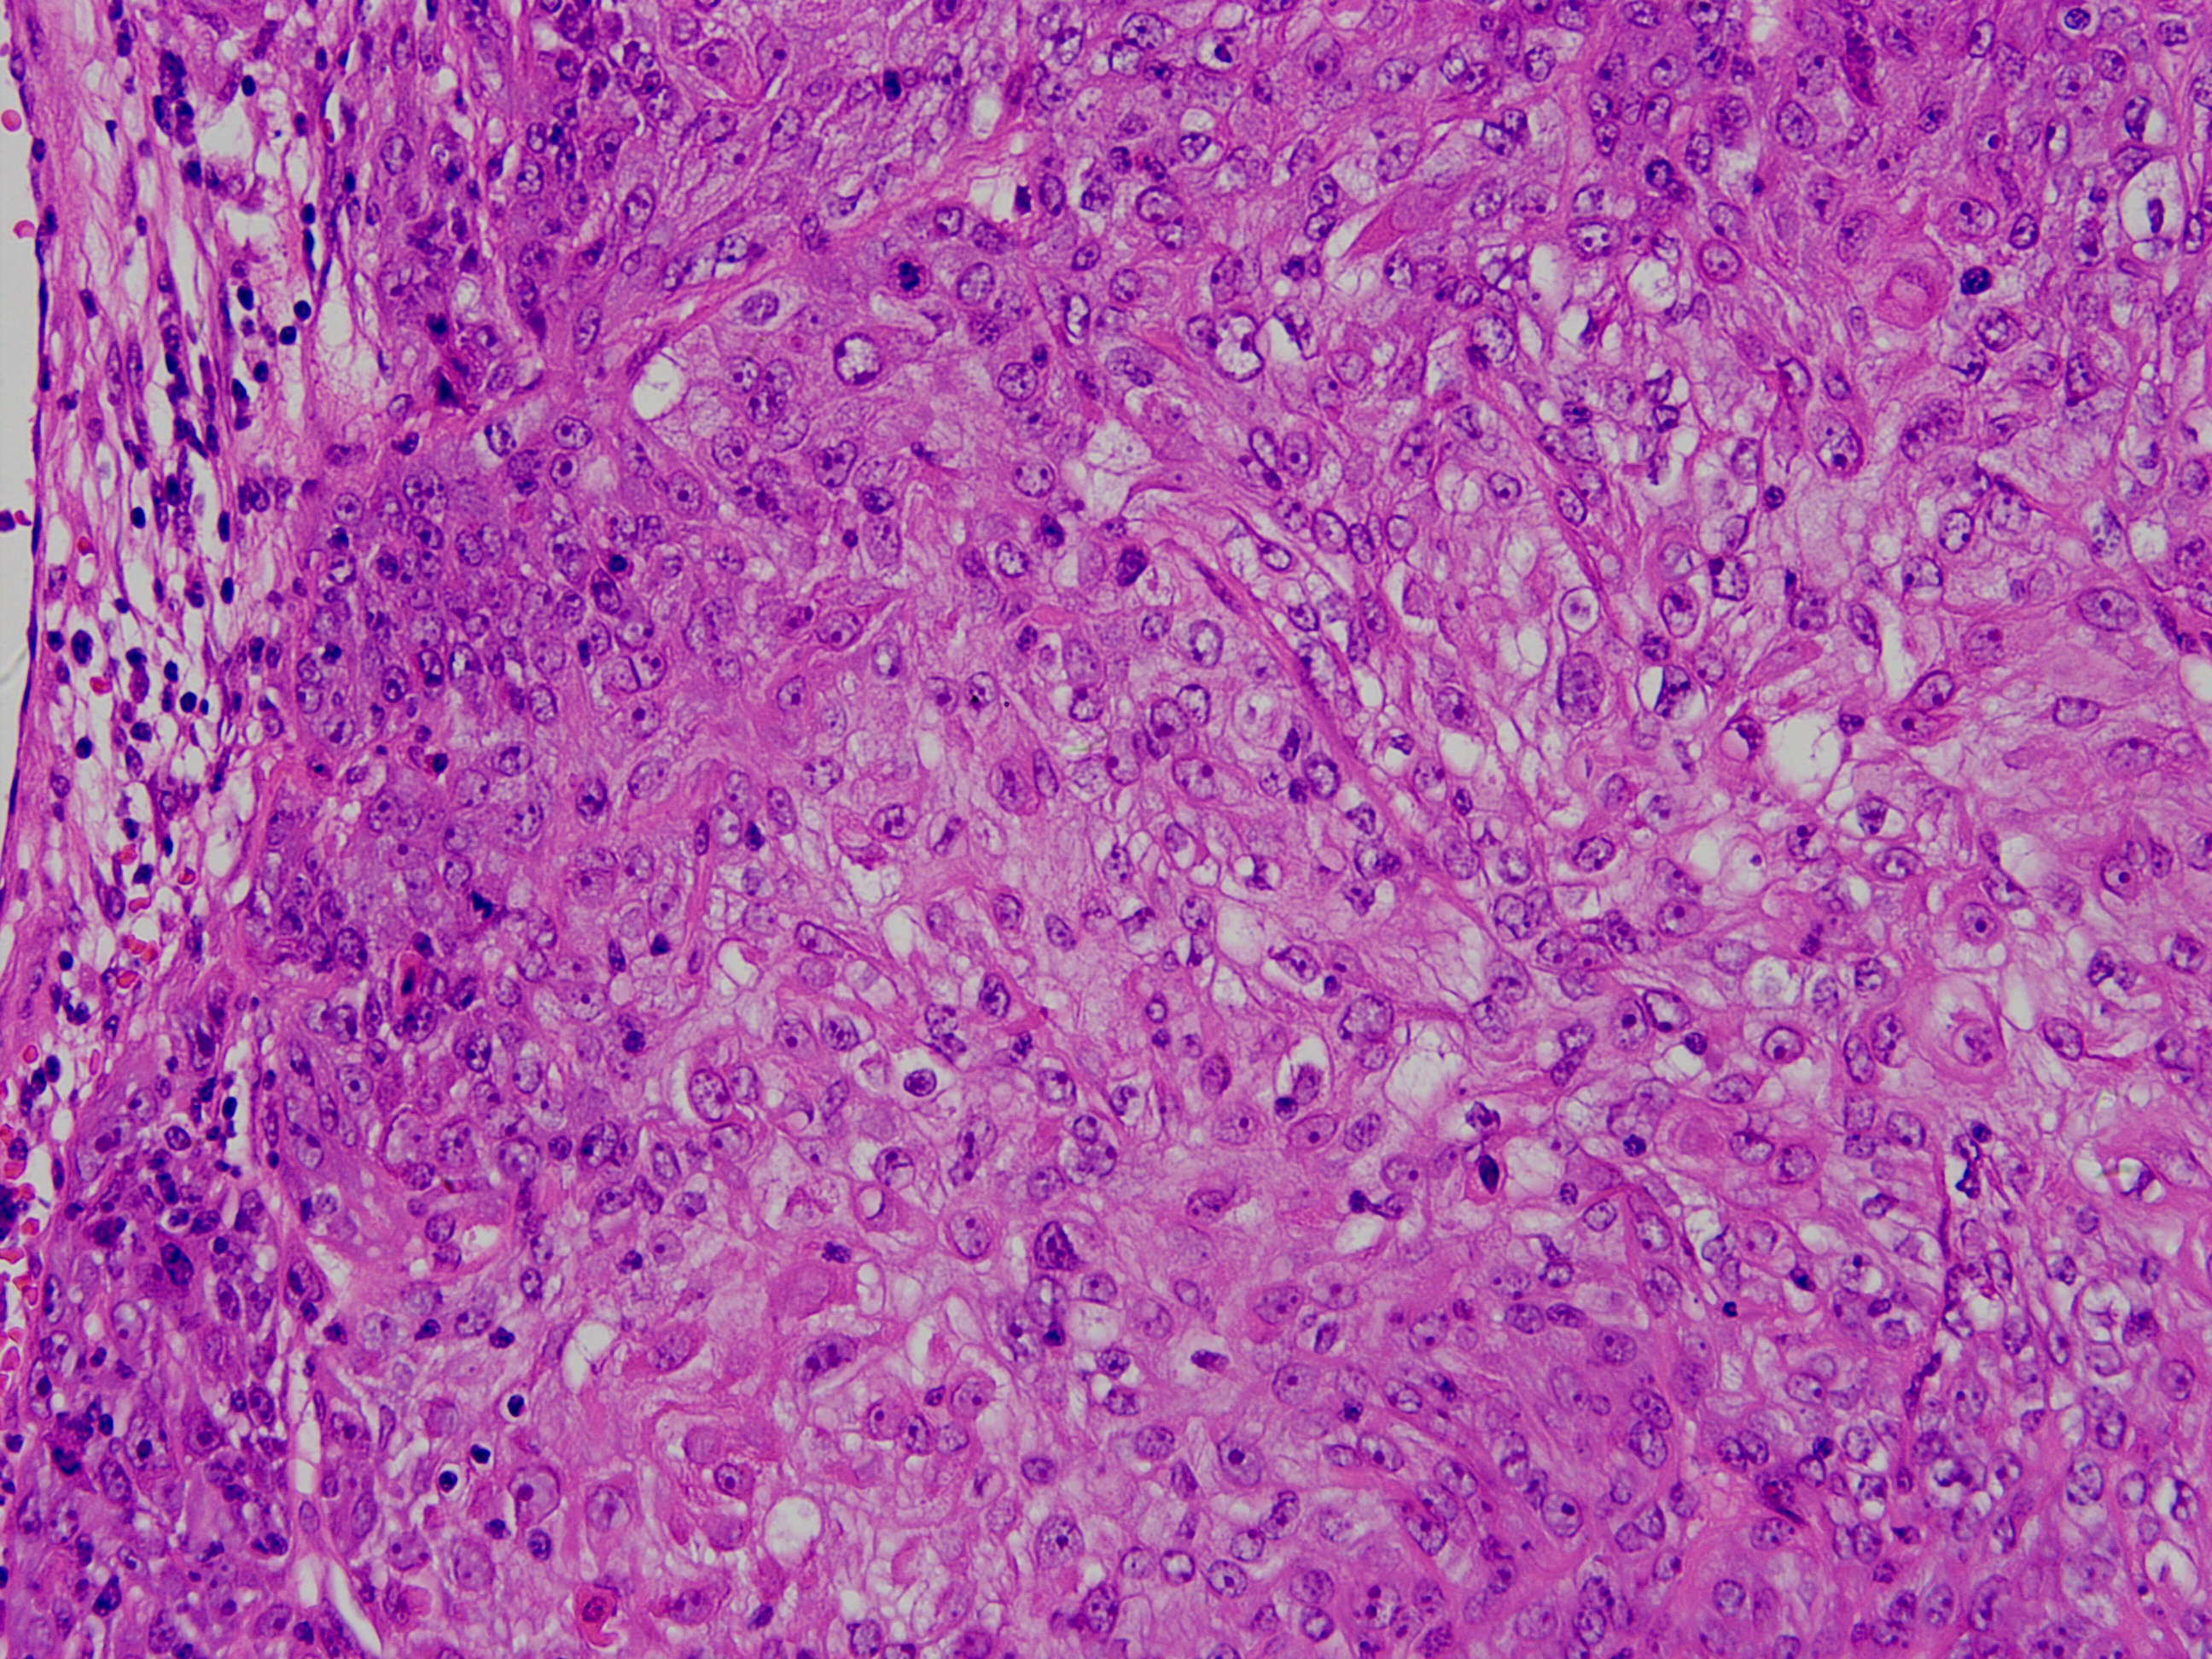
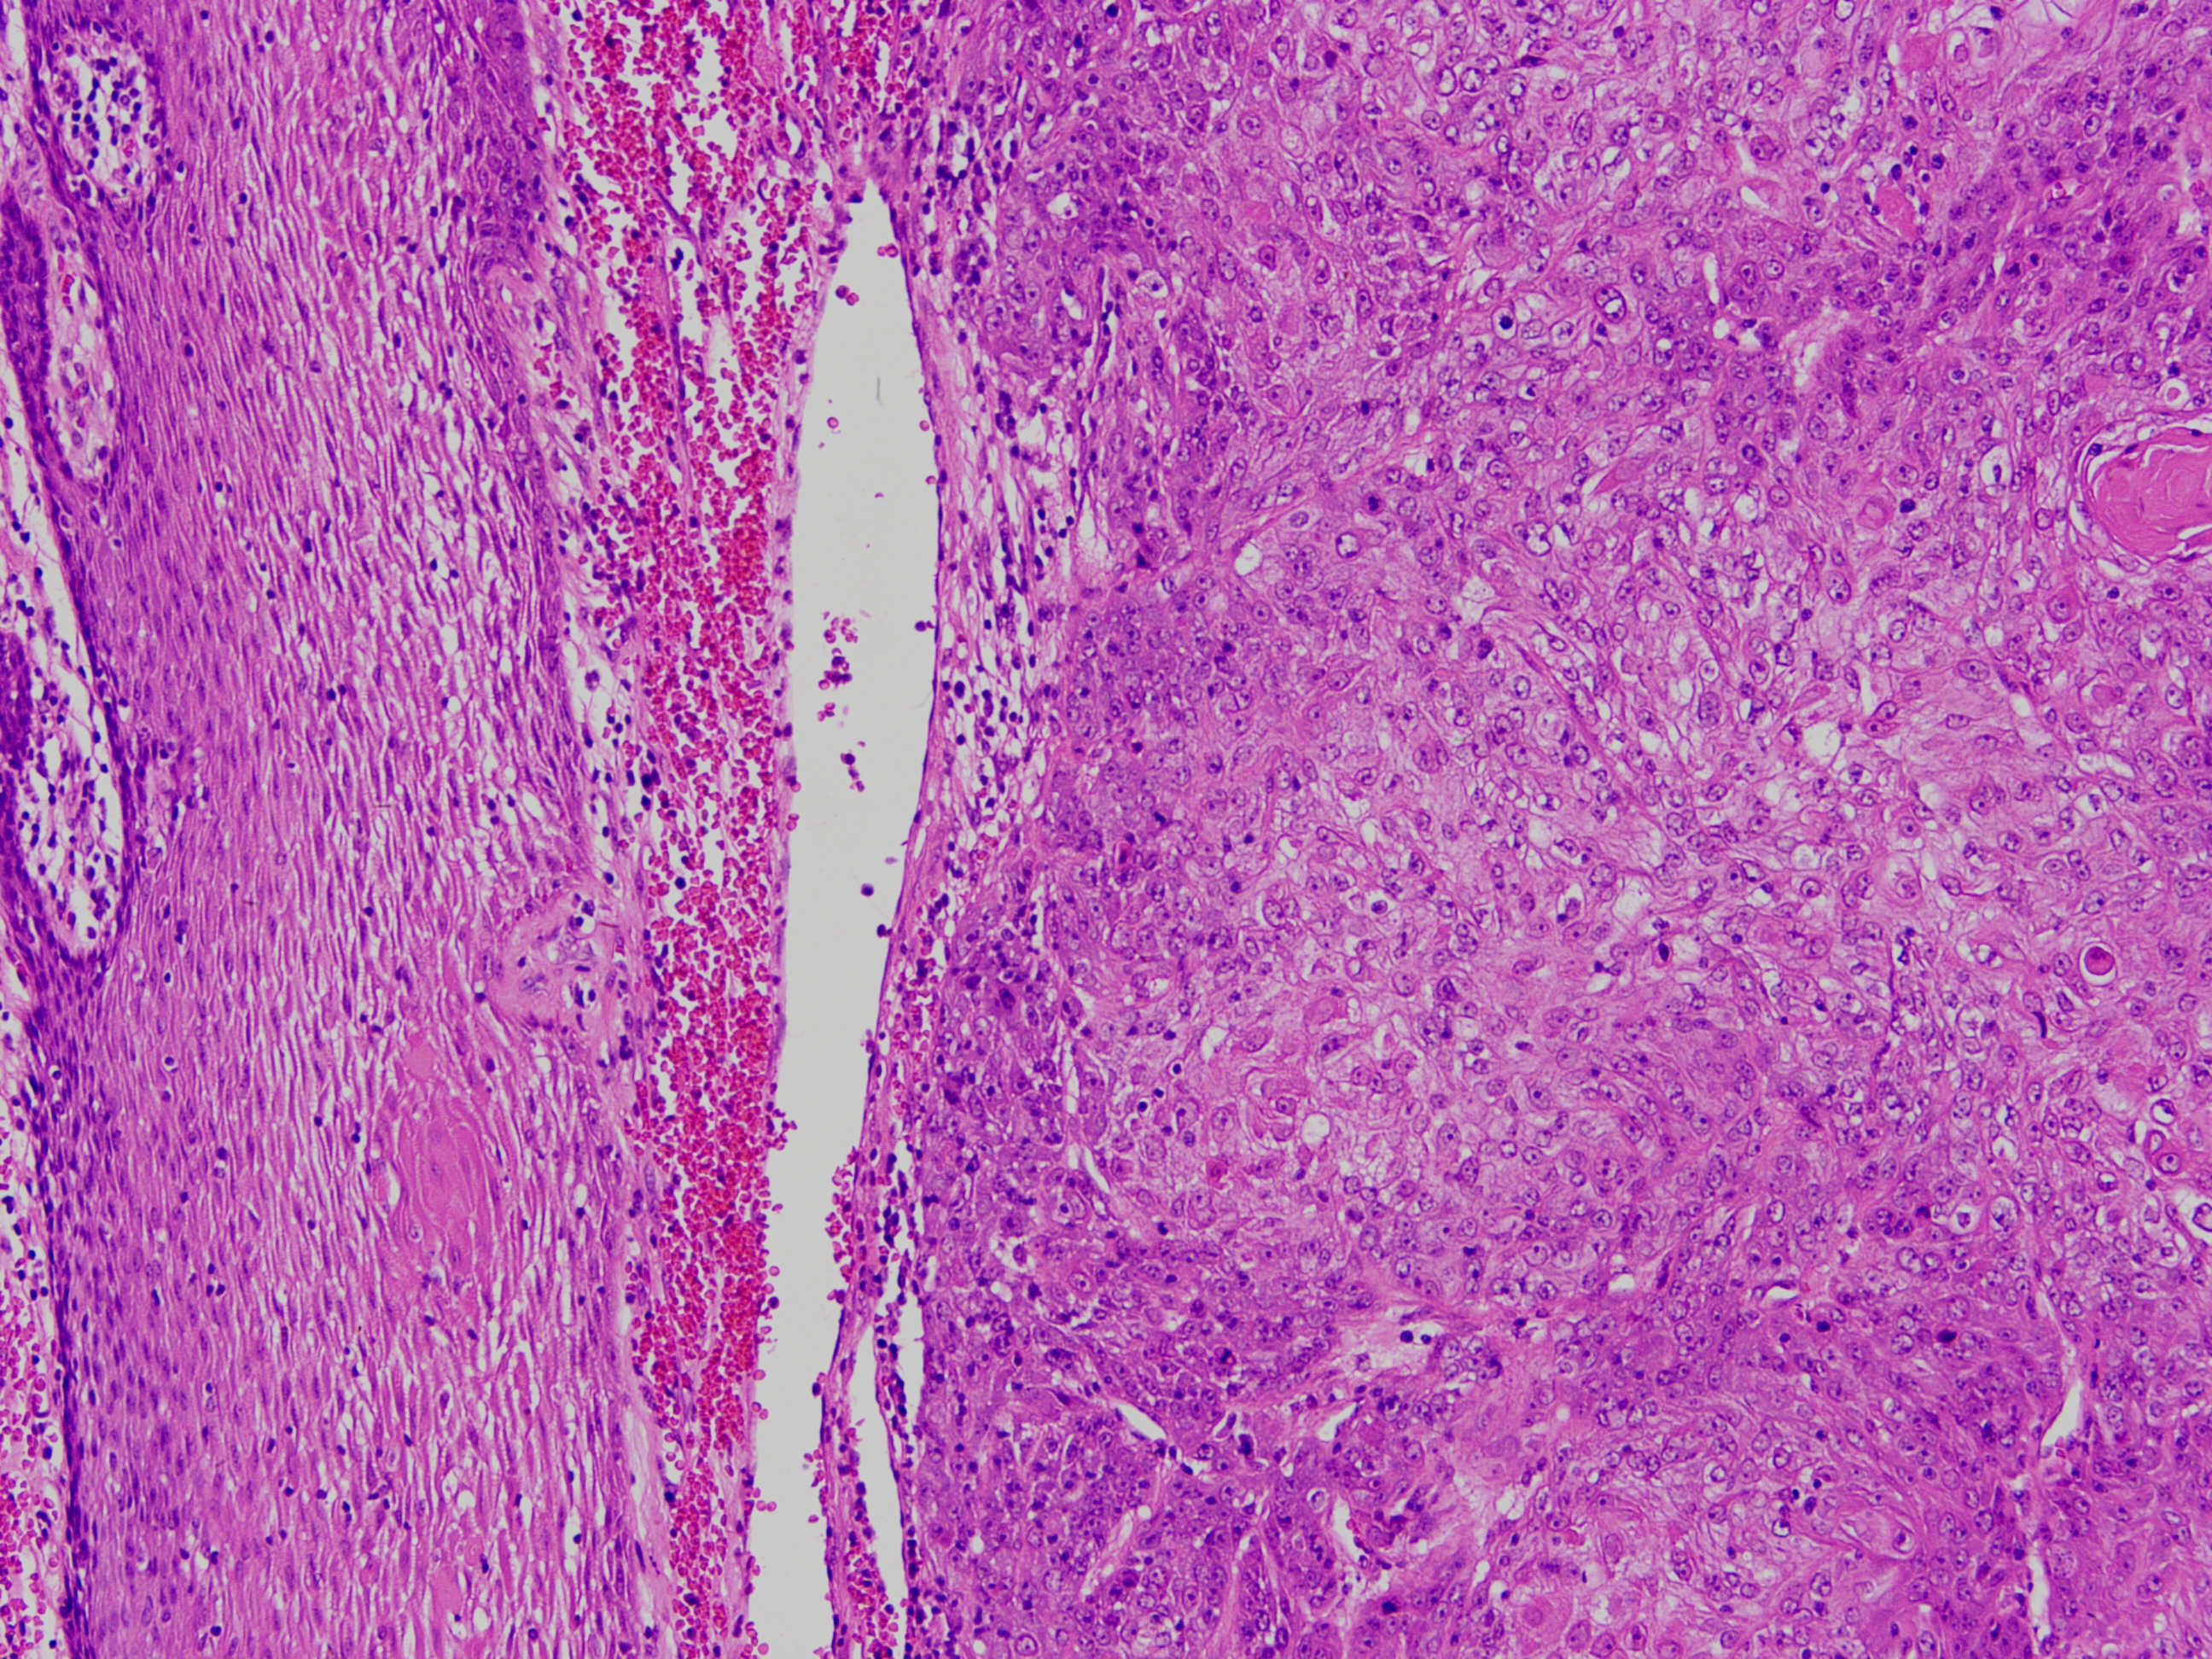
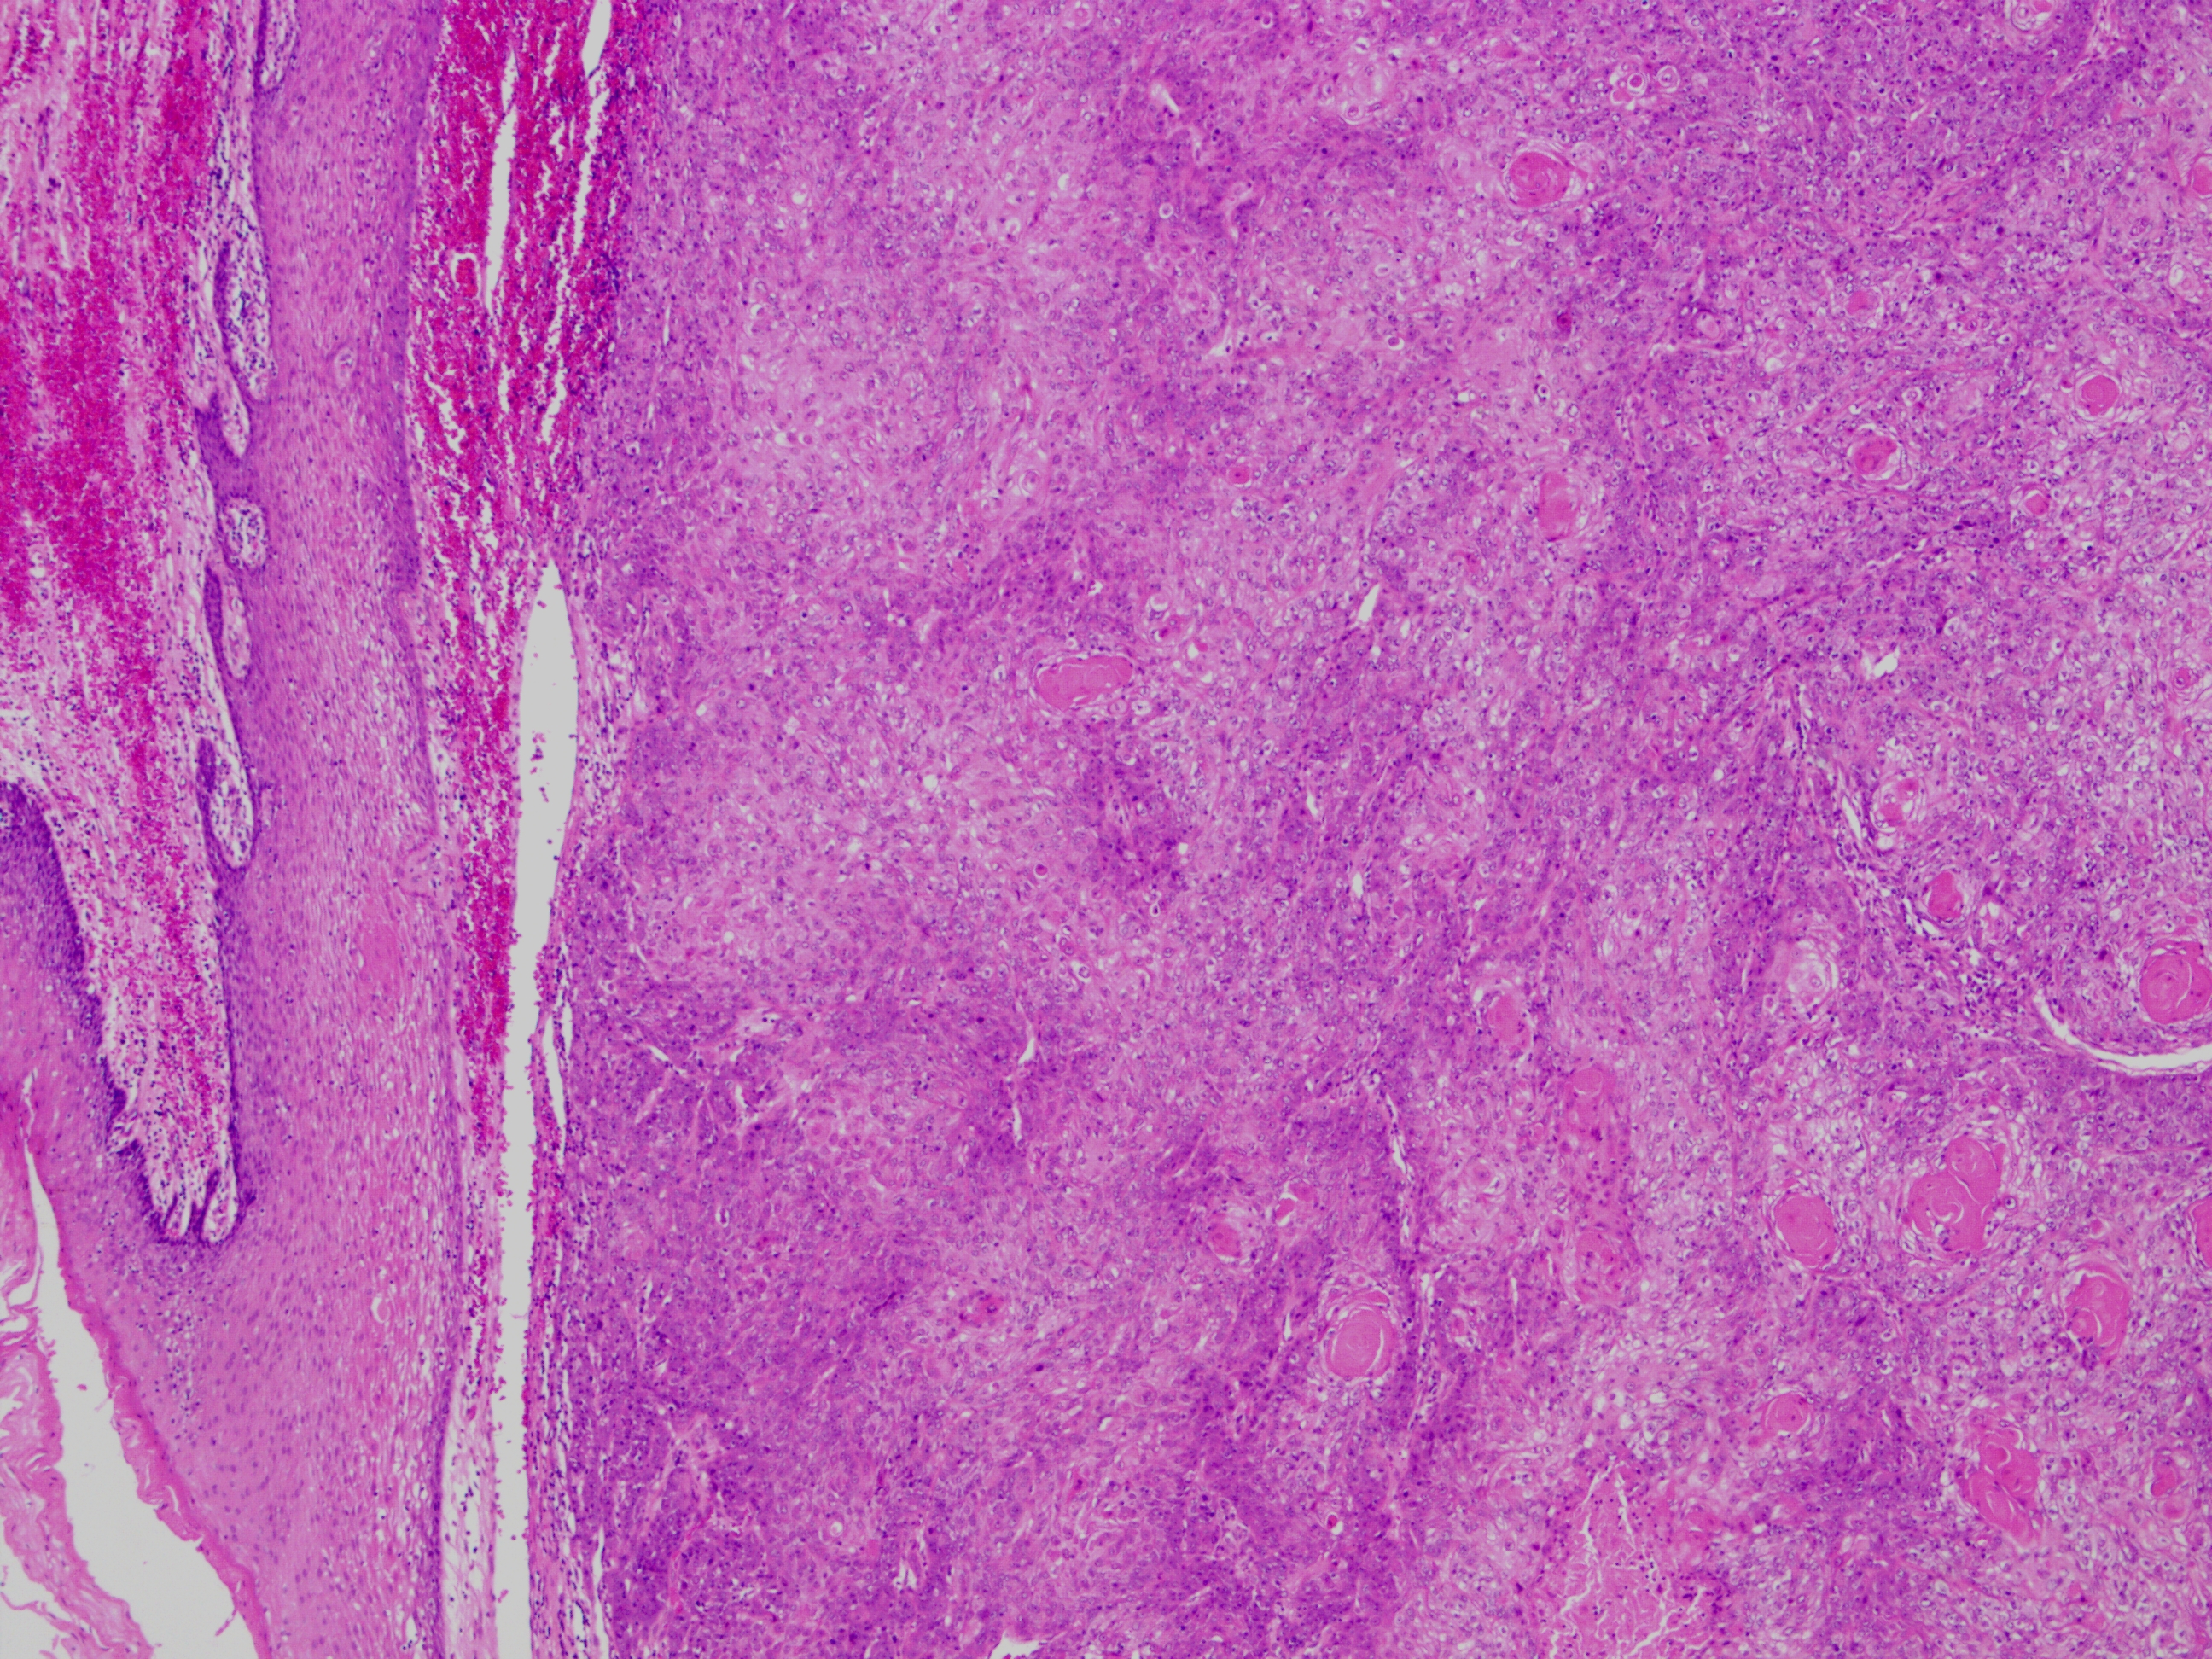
Histology of a lesion of the gingiva or jaw (H&E). The pathologist photographed the lesion with objectives of 20×, 10× and 4×, in that order.
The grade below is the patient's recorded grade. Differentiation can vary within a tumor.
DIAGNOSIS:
Squamous cell carcinoma (SCC), moderately differentiated.